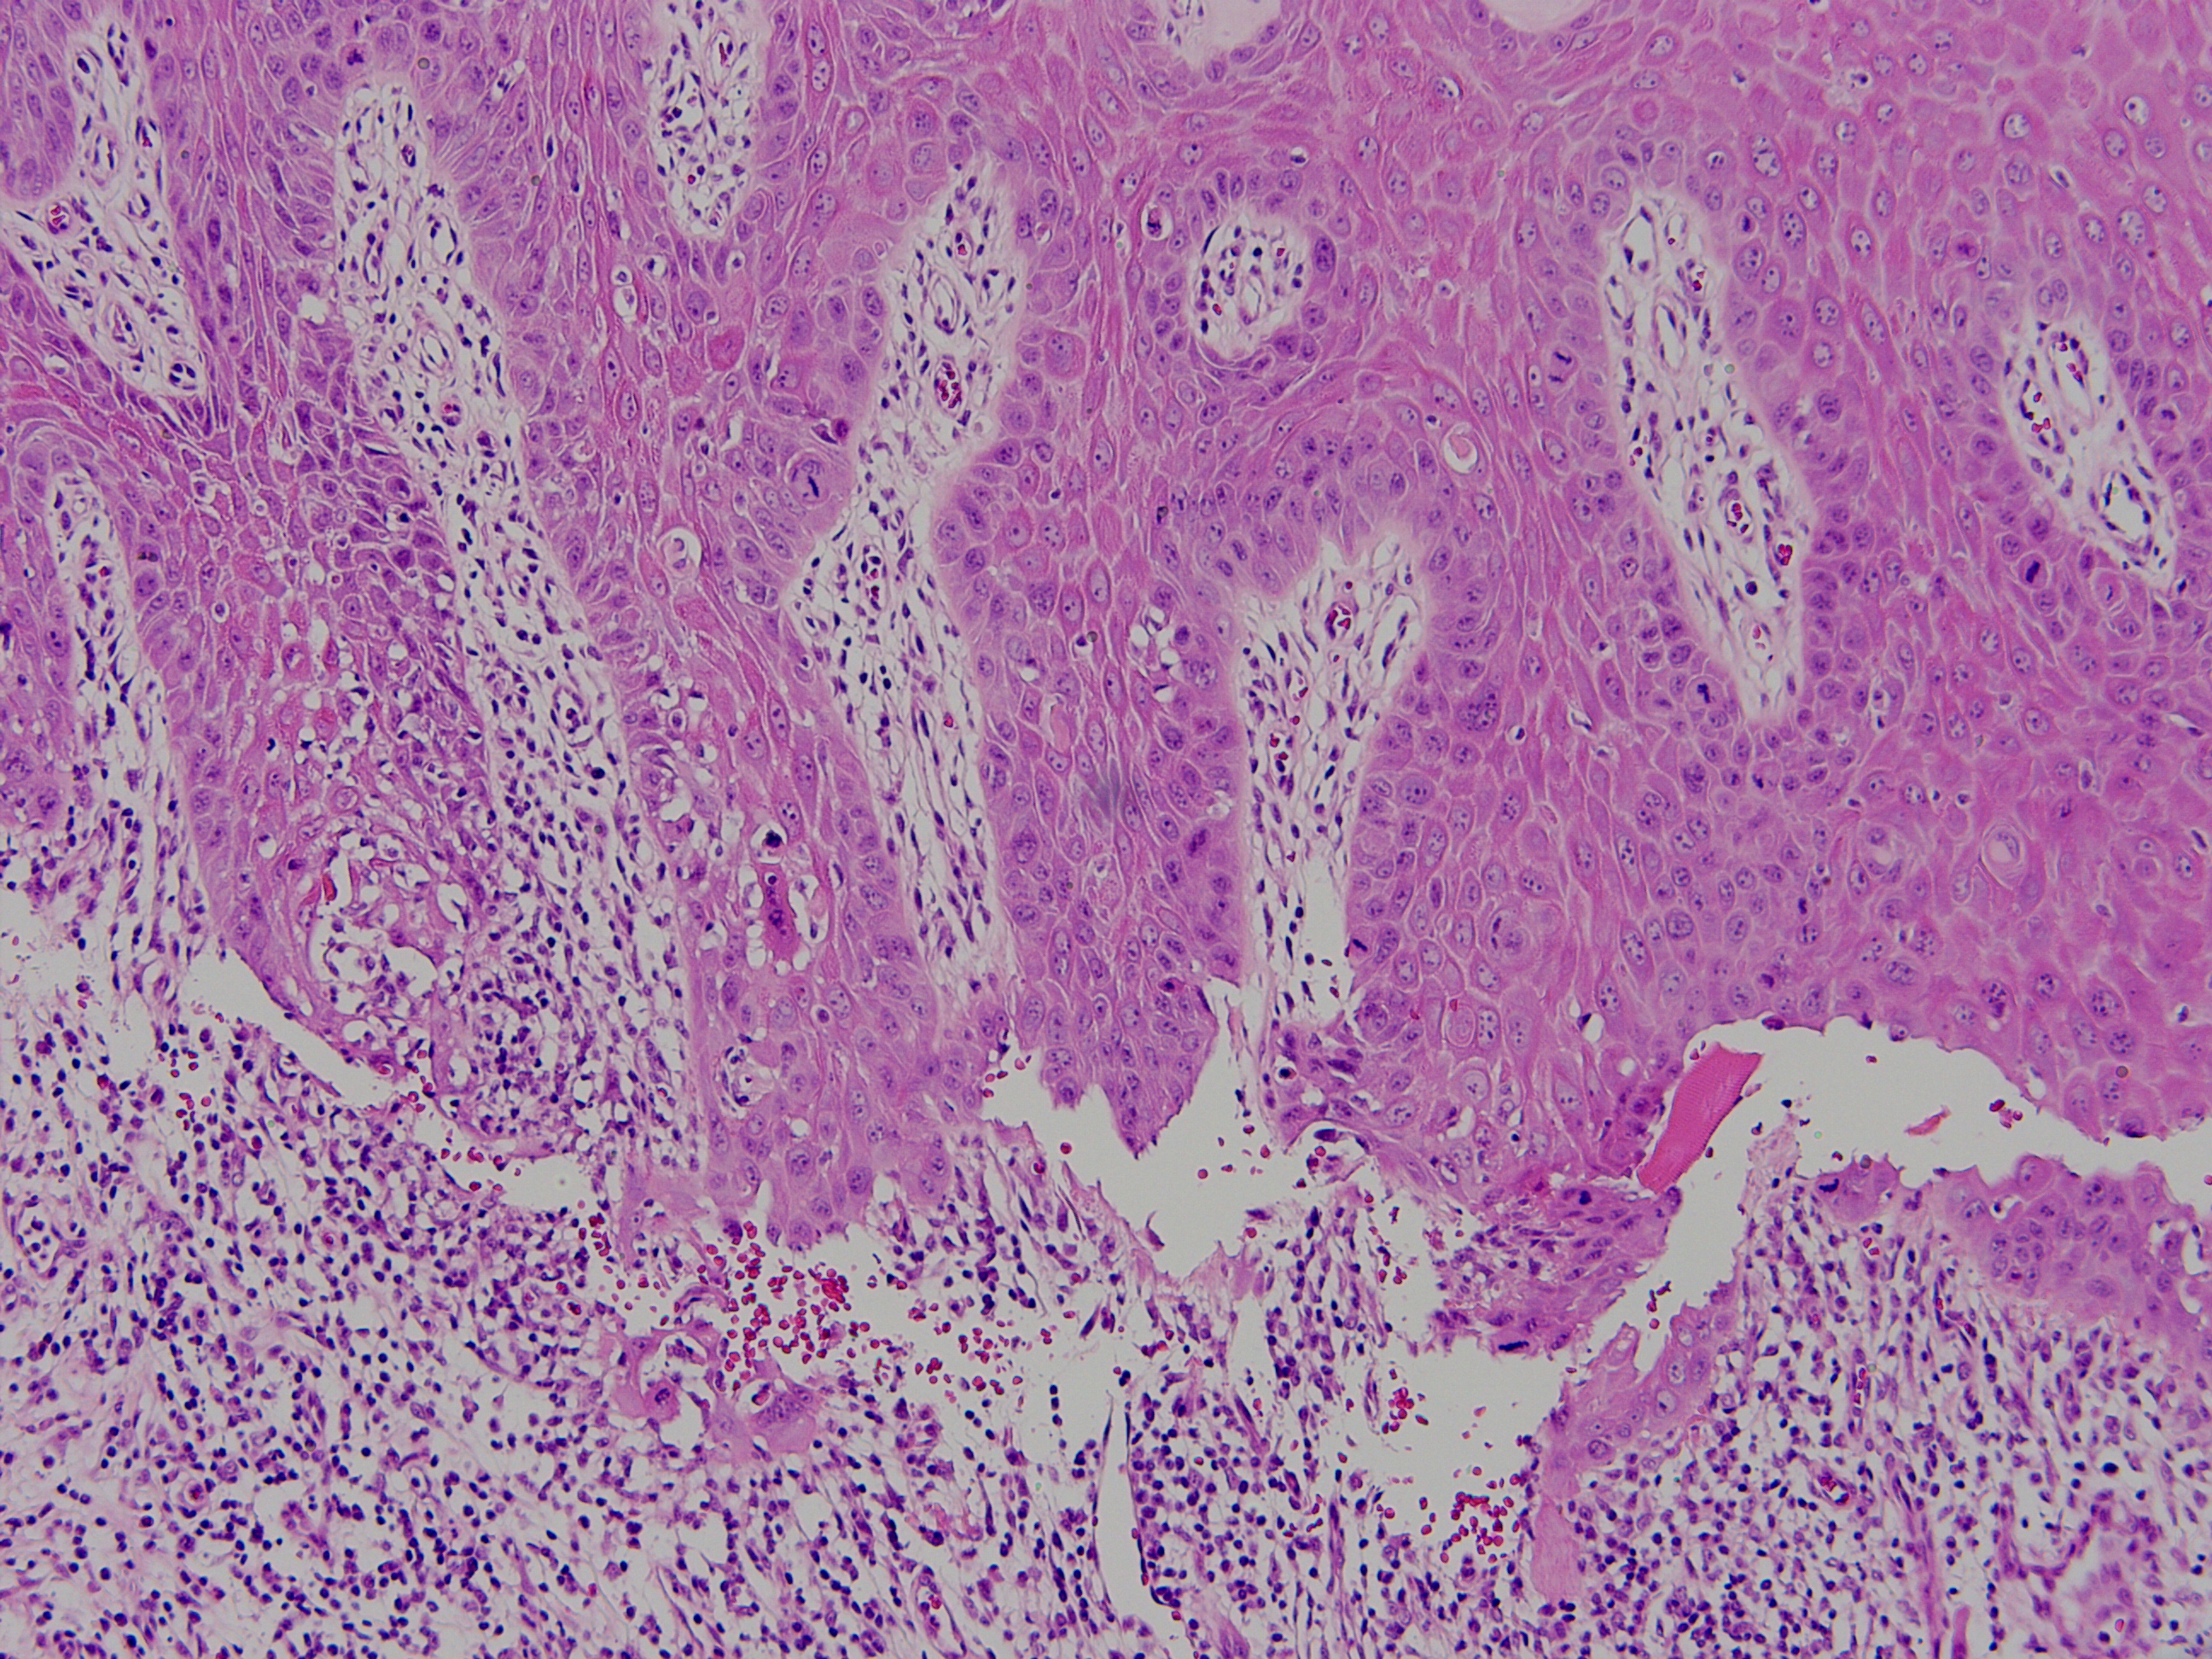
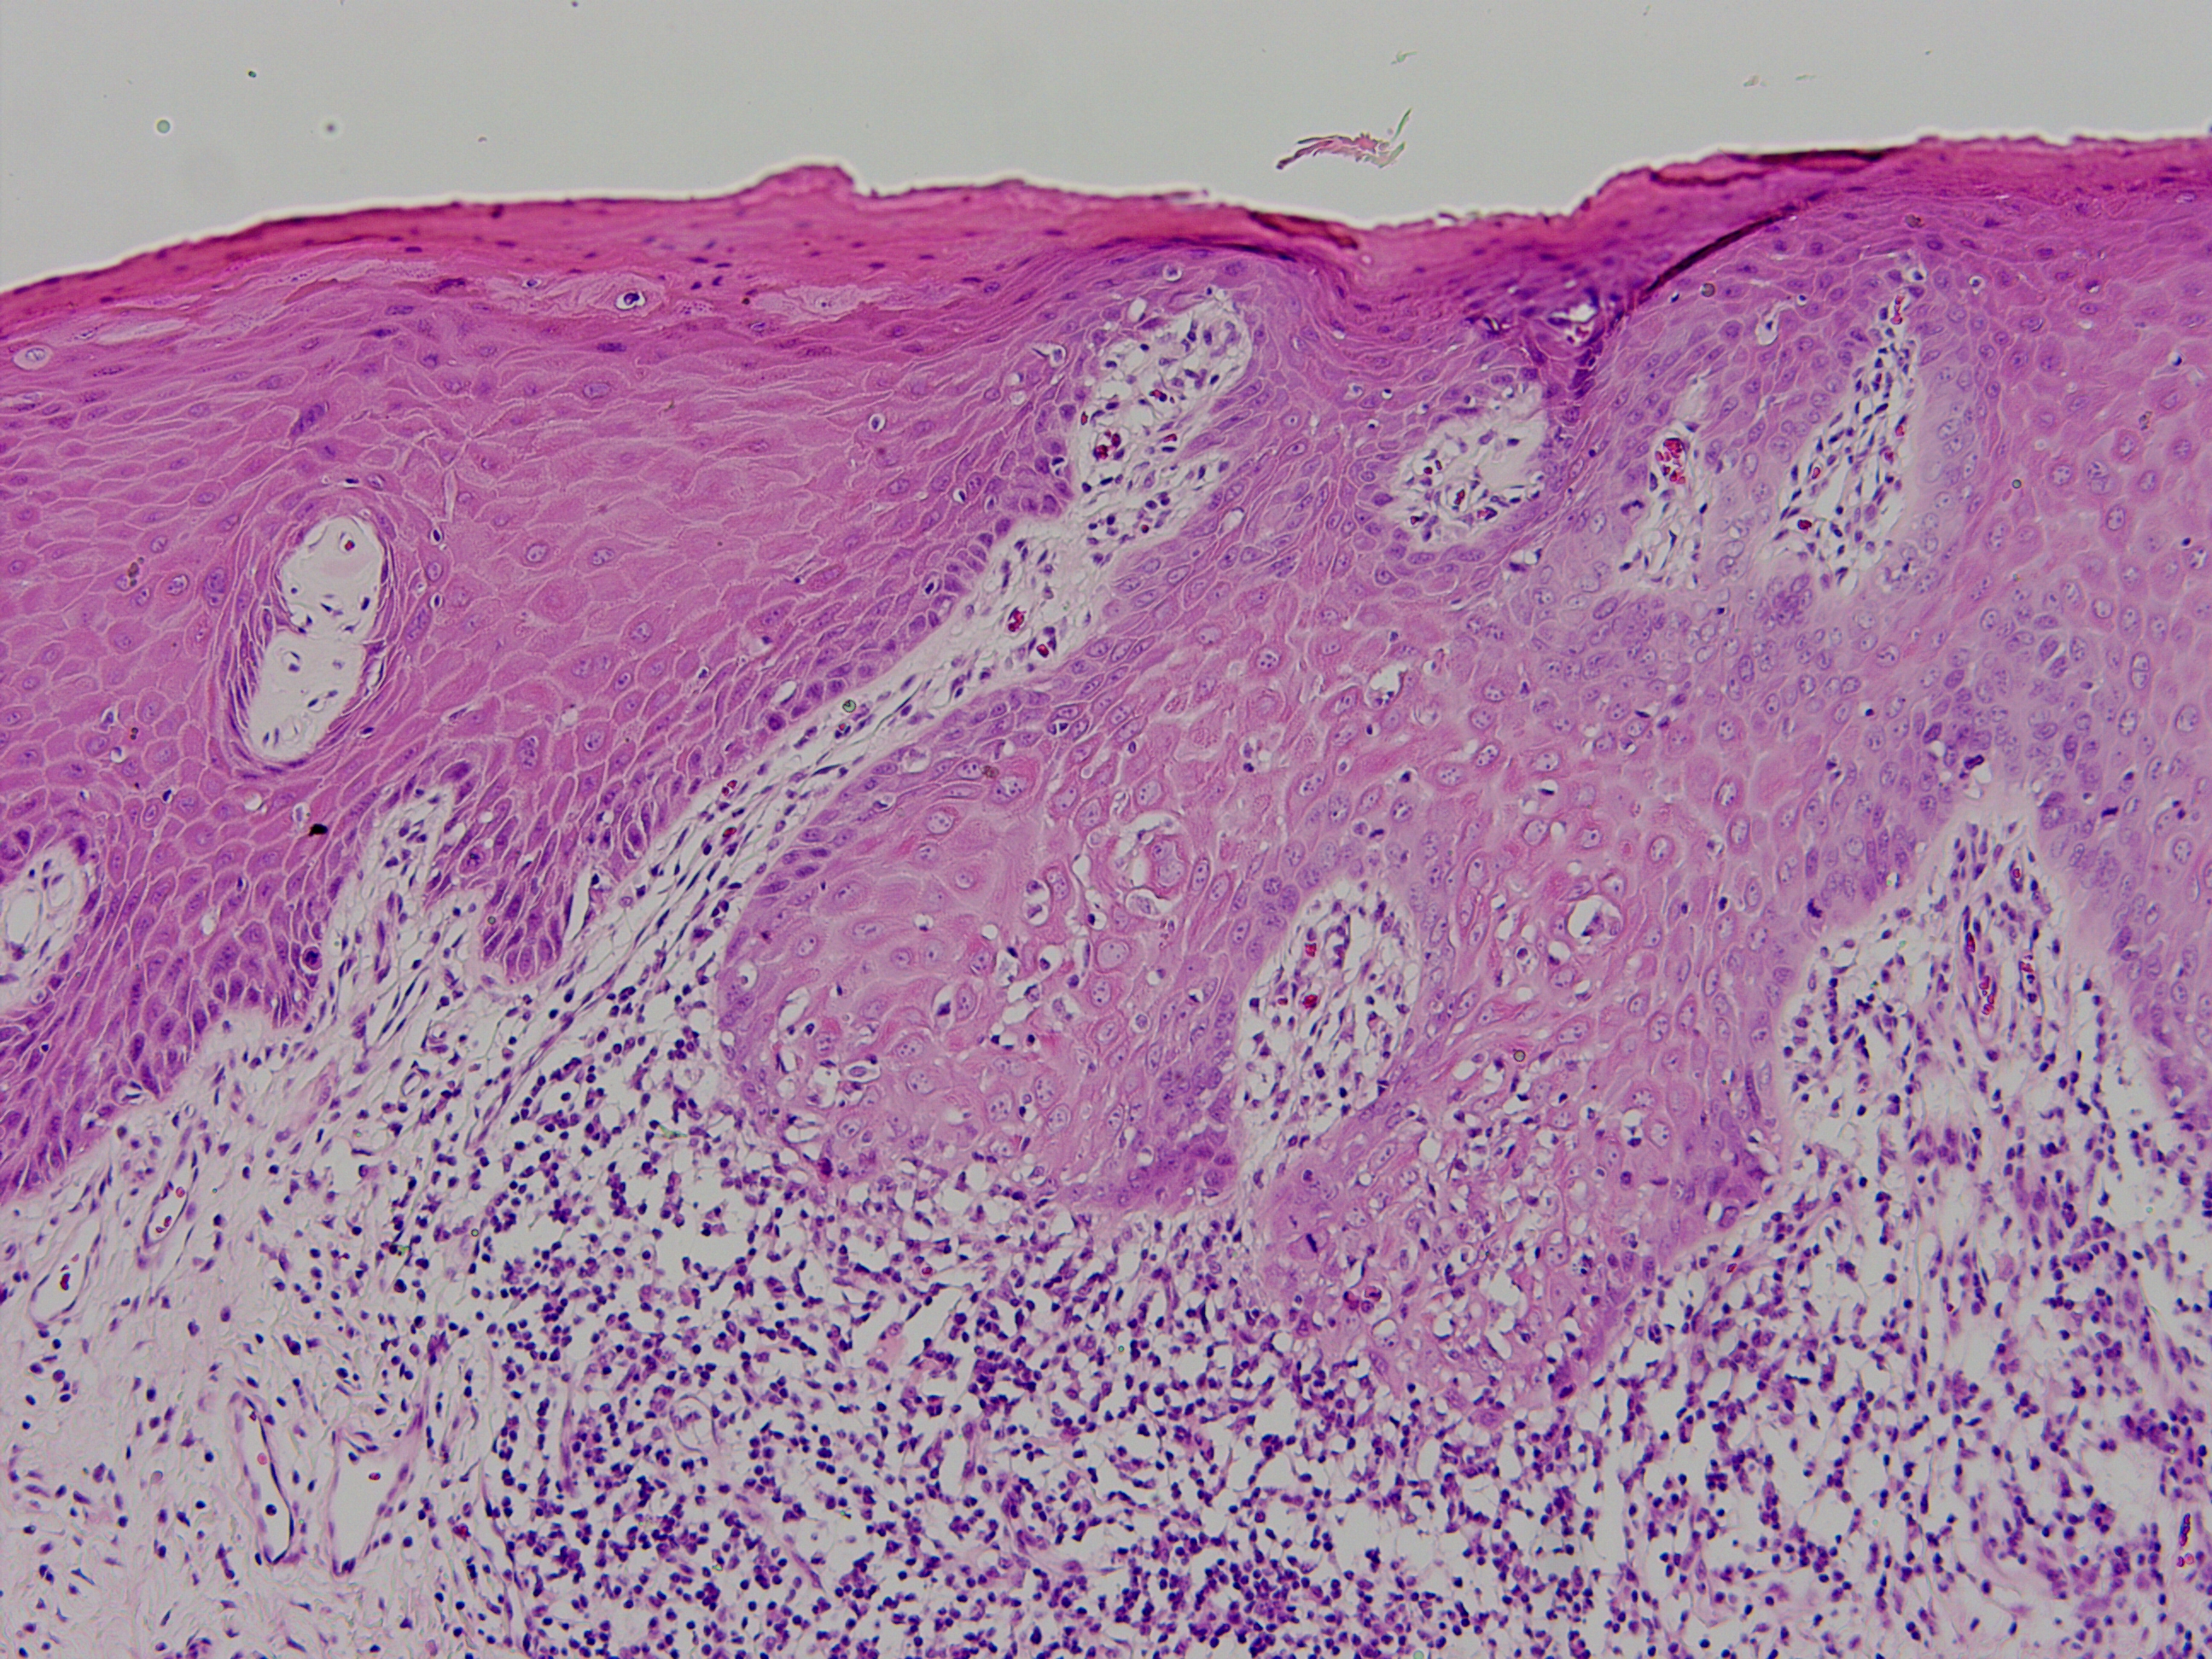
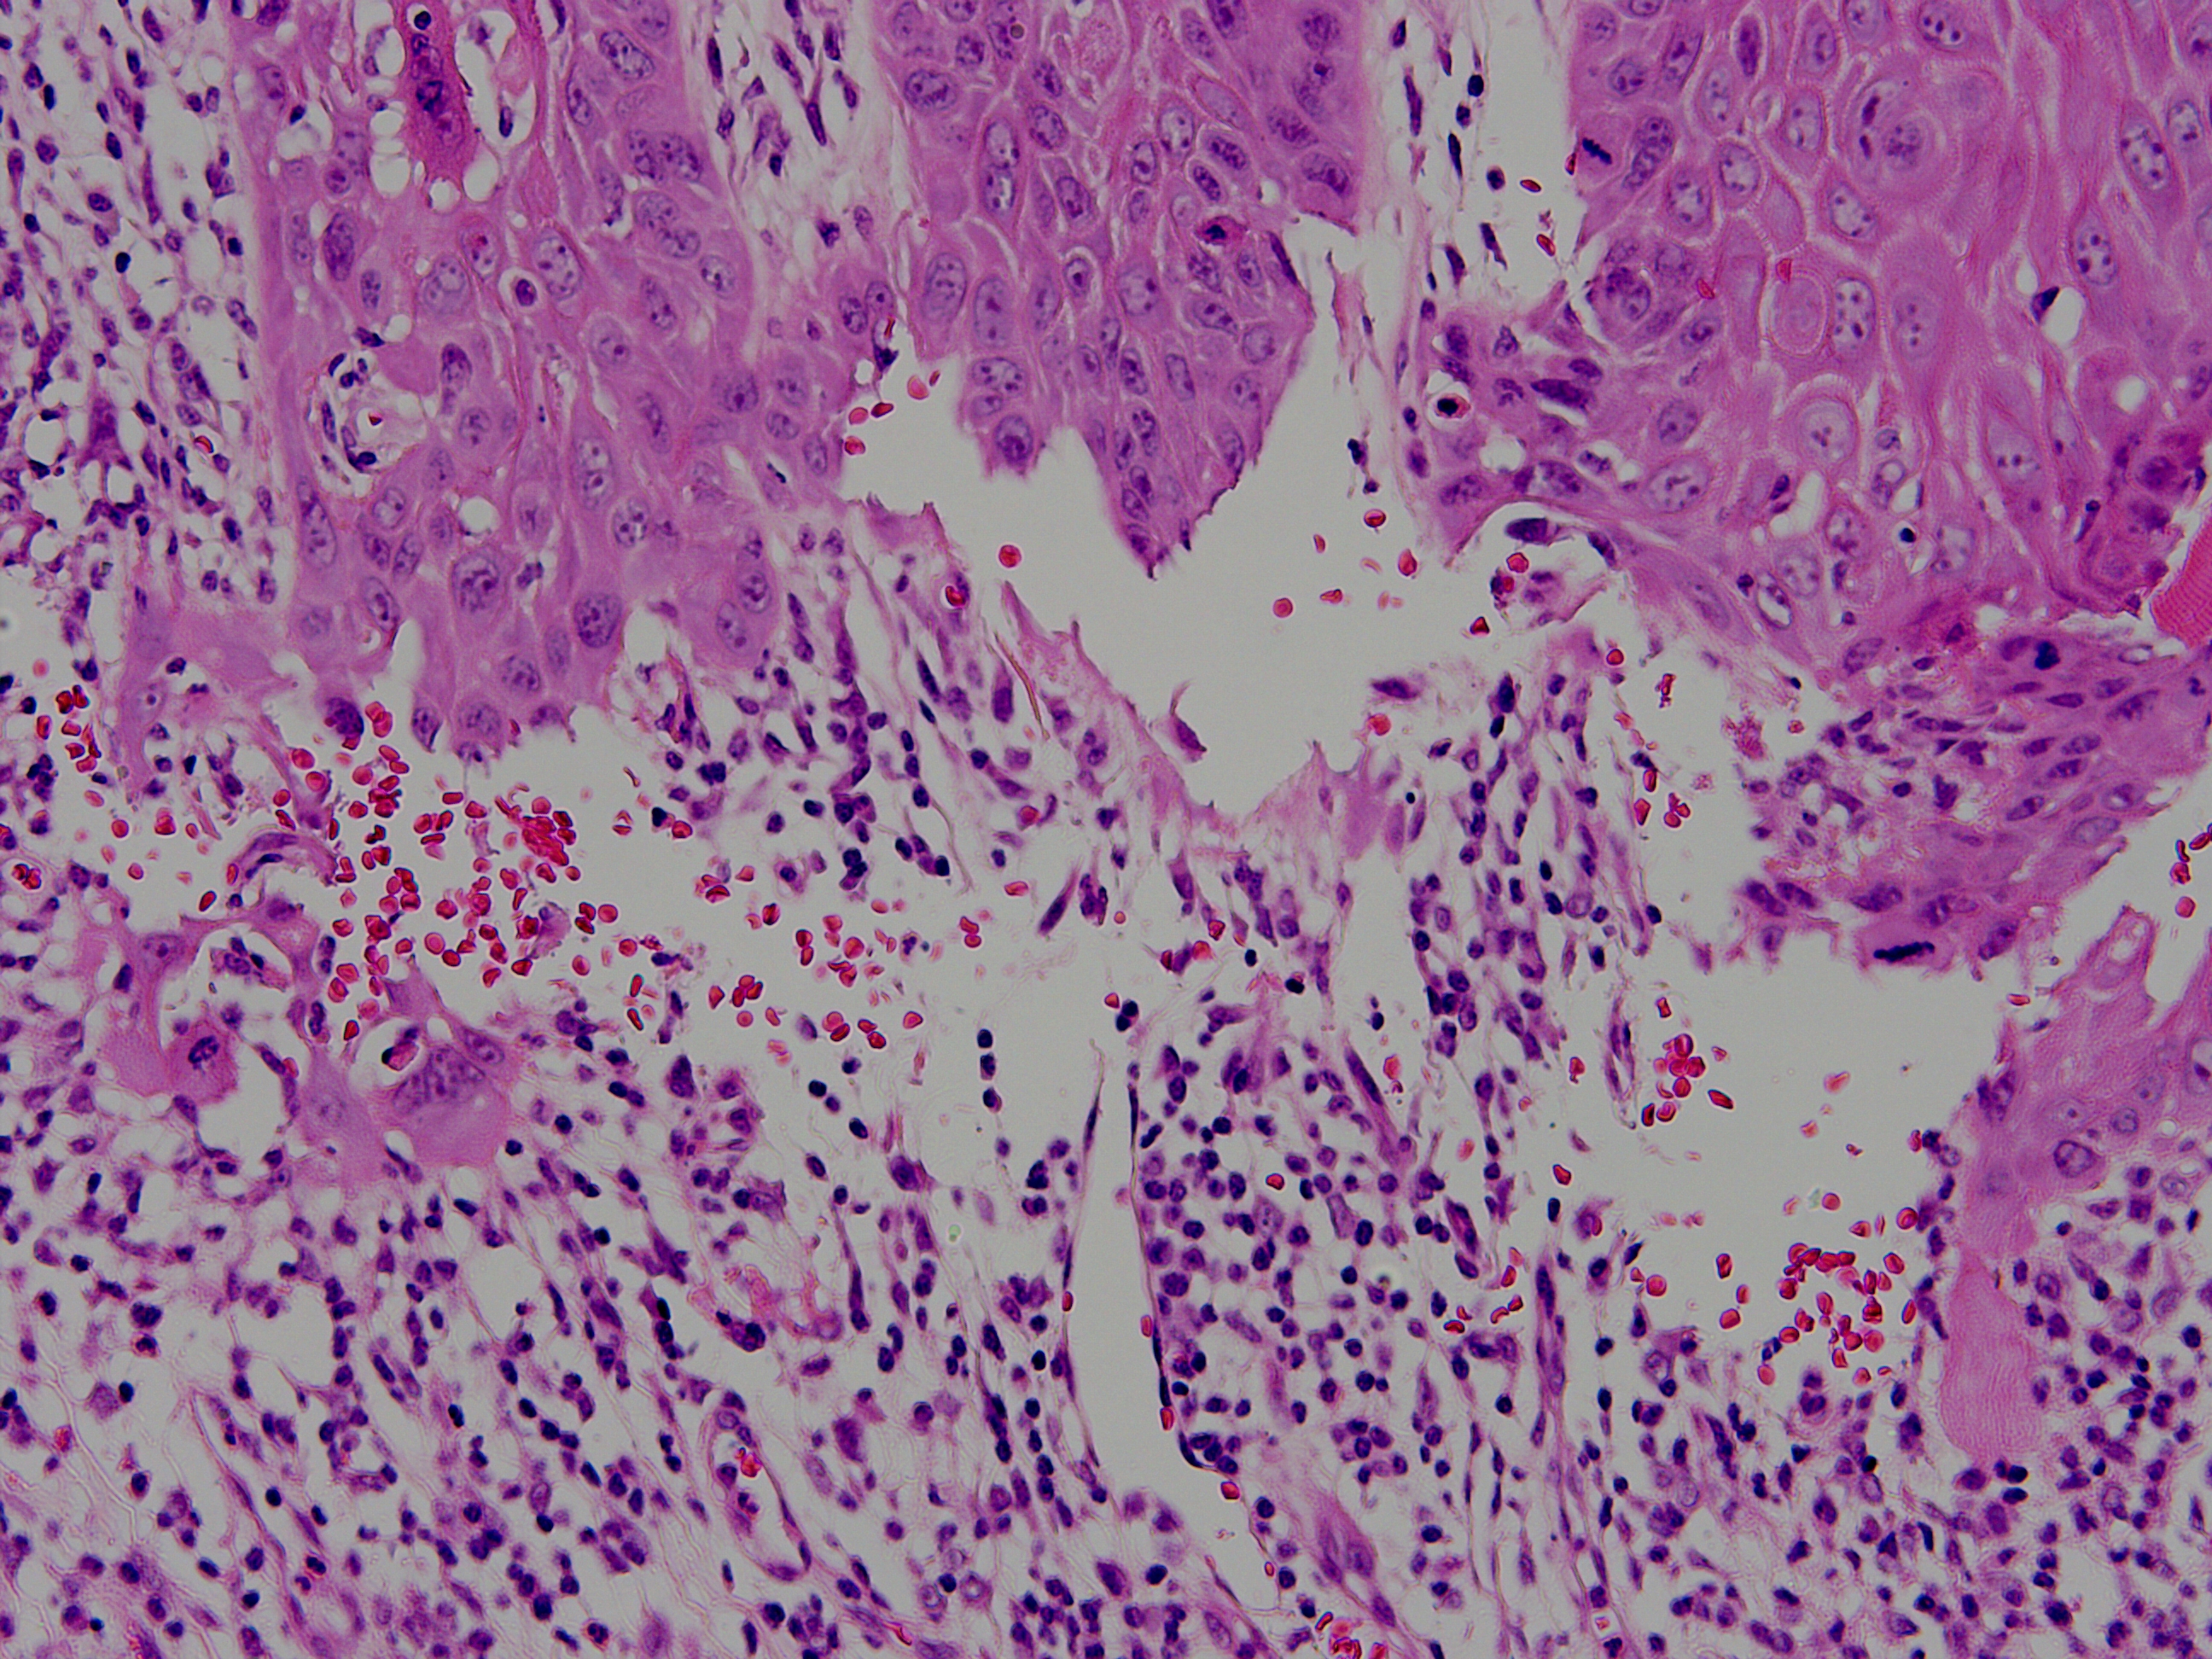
Formalin-fixed, paraffin-embedded tissue from the tongue, stained with H&E; three microscope photos from the tumor.
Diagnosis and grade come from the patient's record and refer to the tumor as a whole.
{
  "diagnosis": "oral squamous cell carcinoma",
  "differentiation": "well differentiated"
}